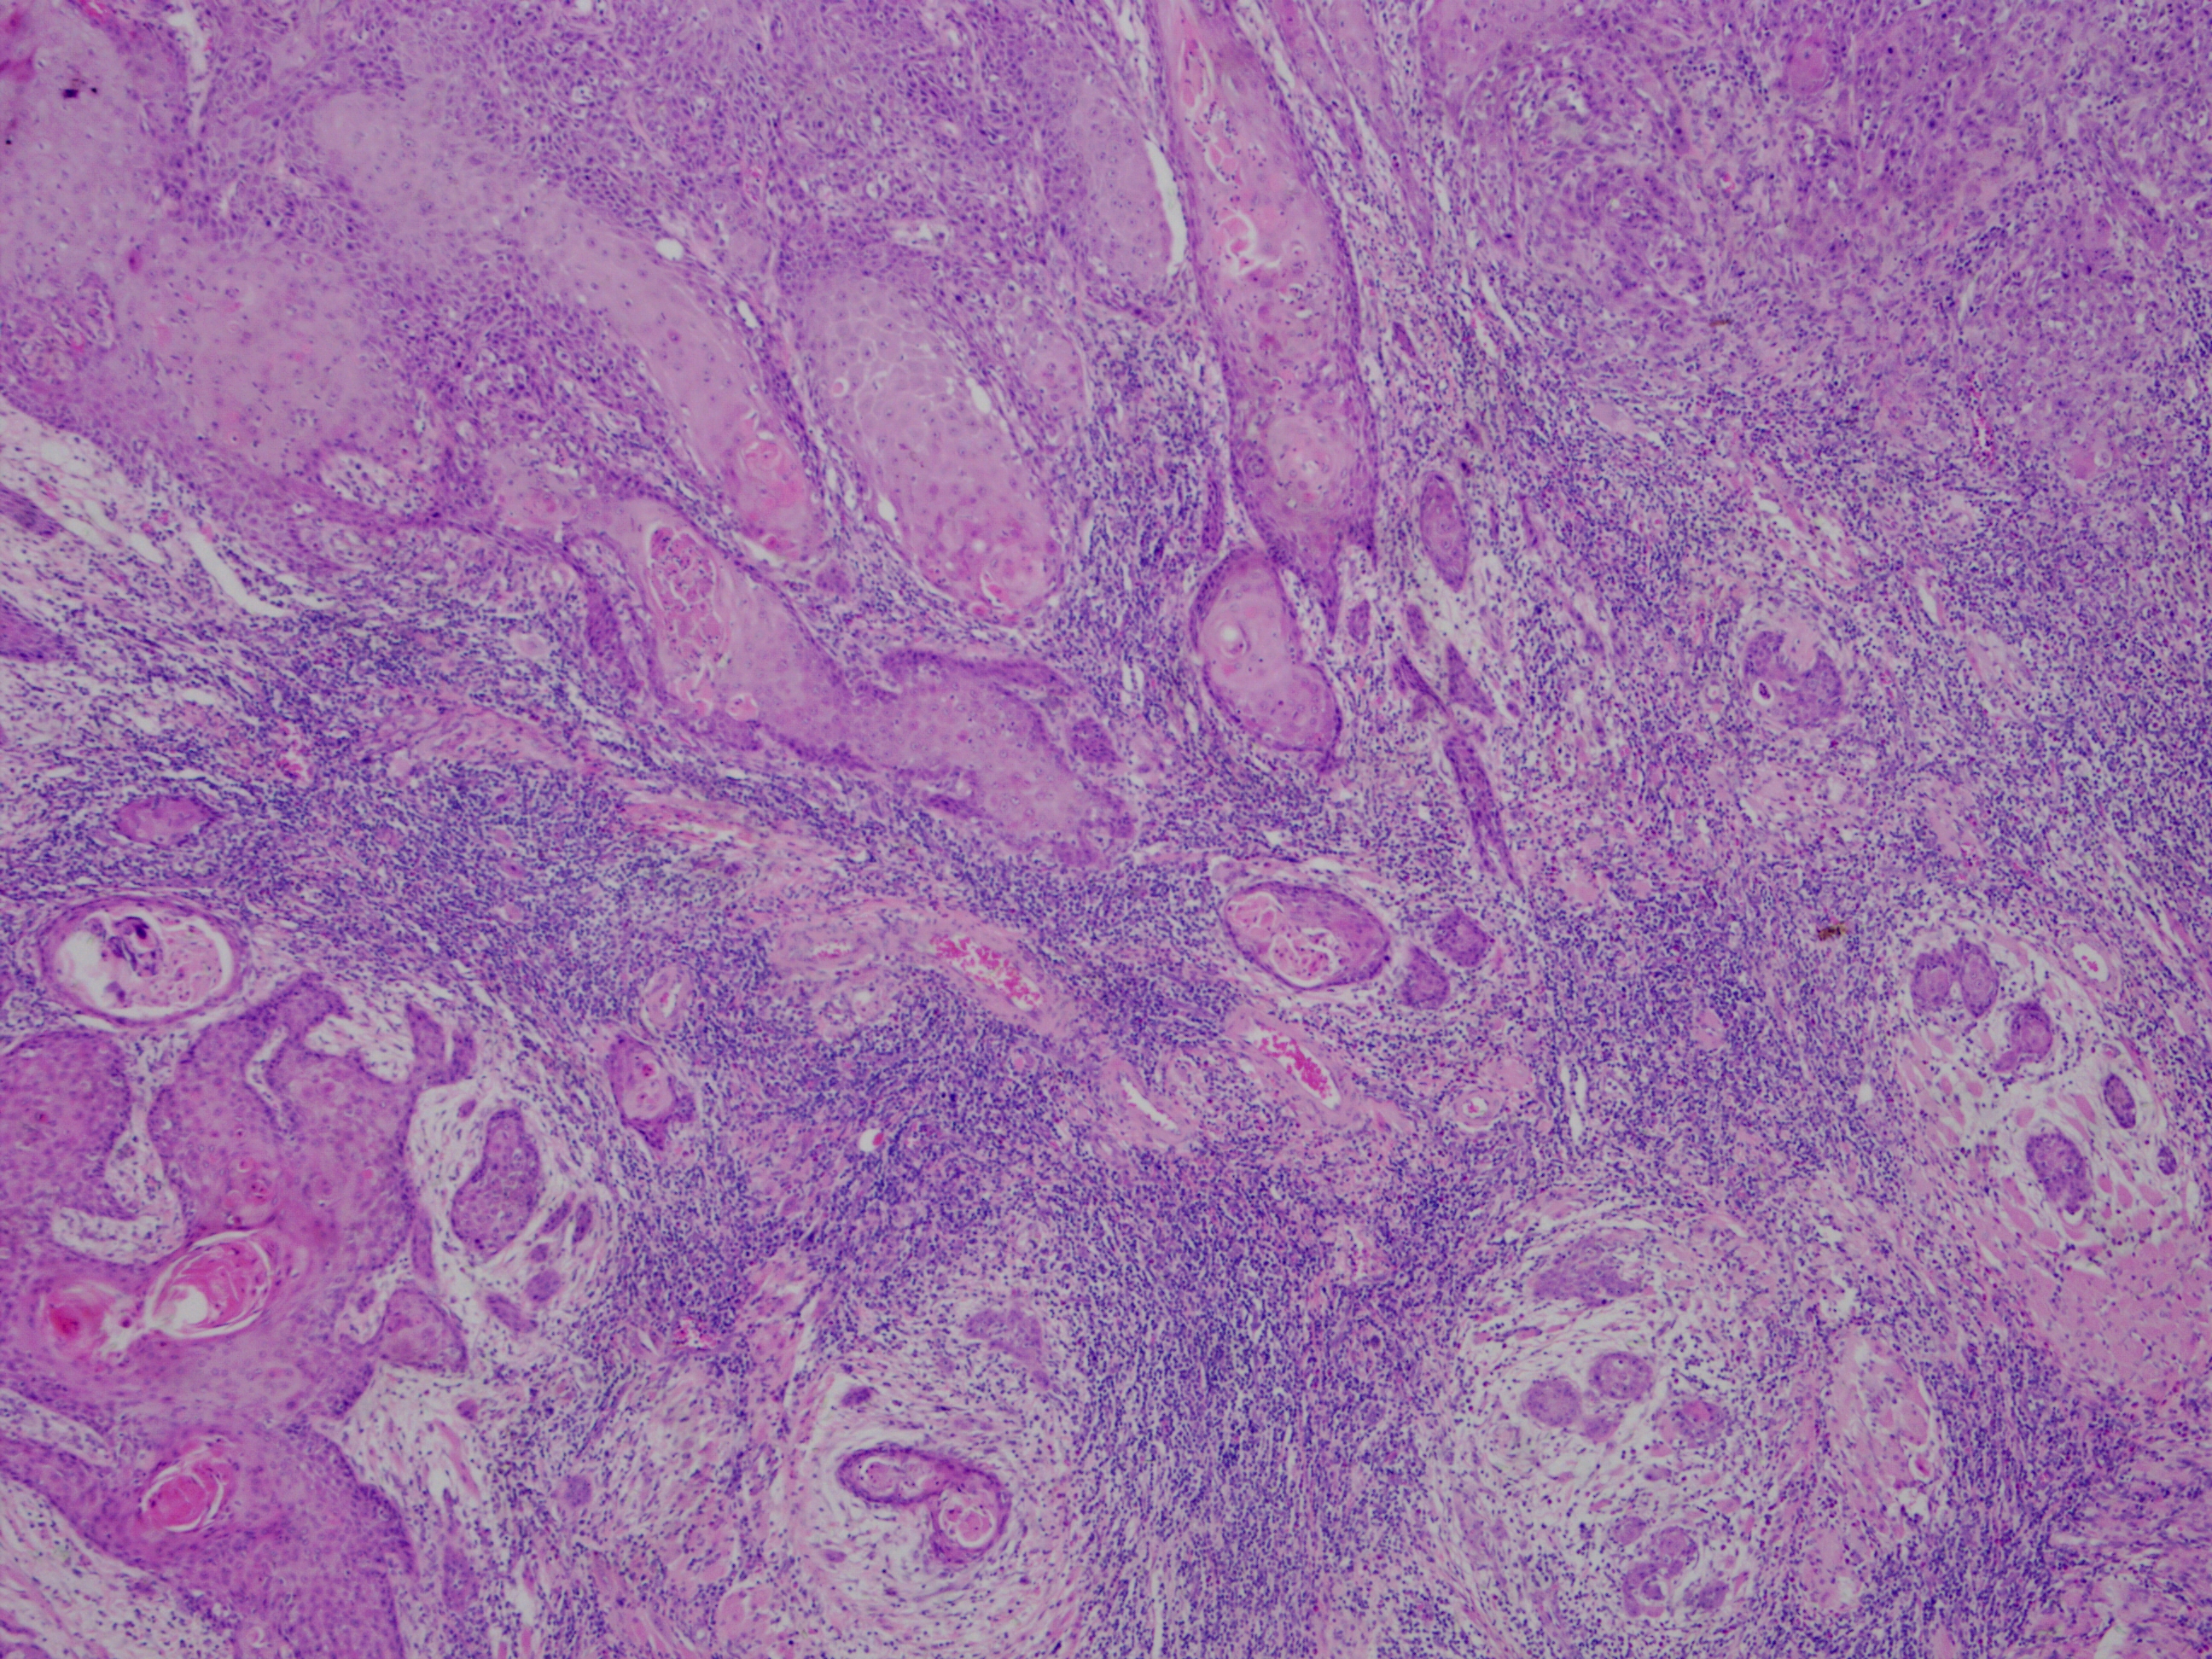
Figure 1. H&E, 4x objective.
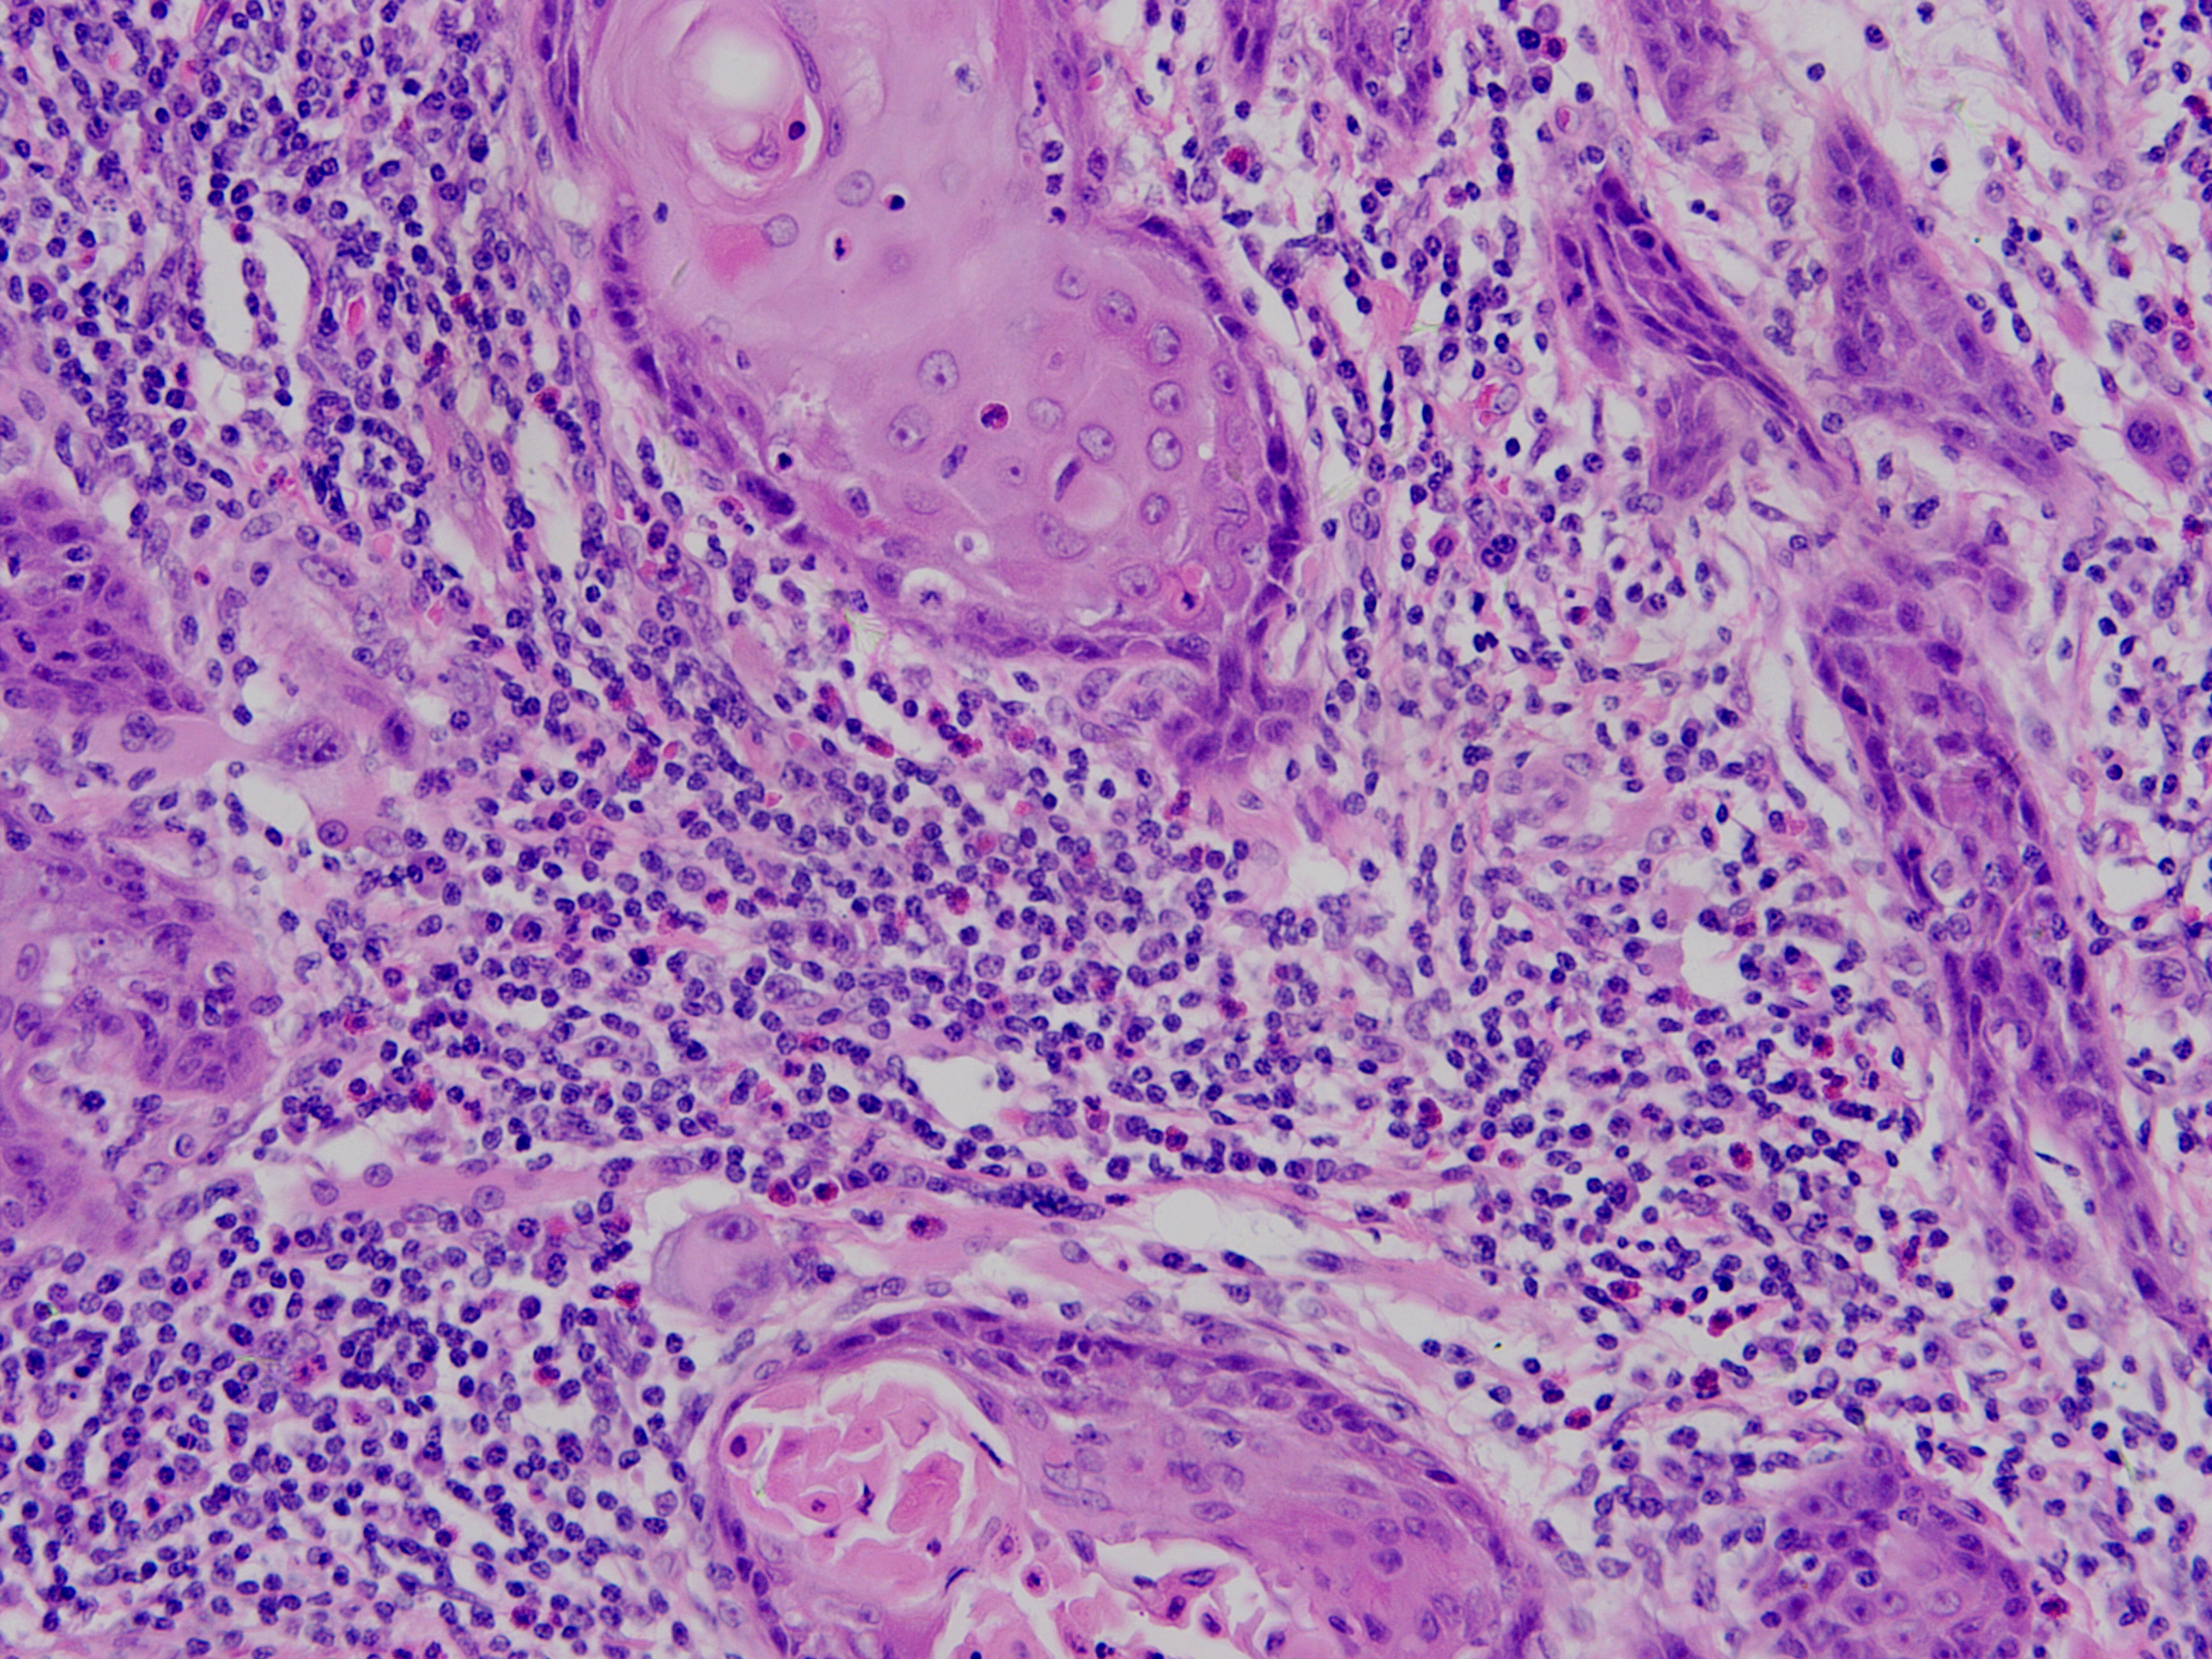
Figure 2. H&E, 20x objective.
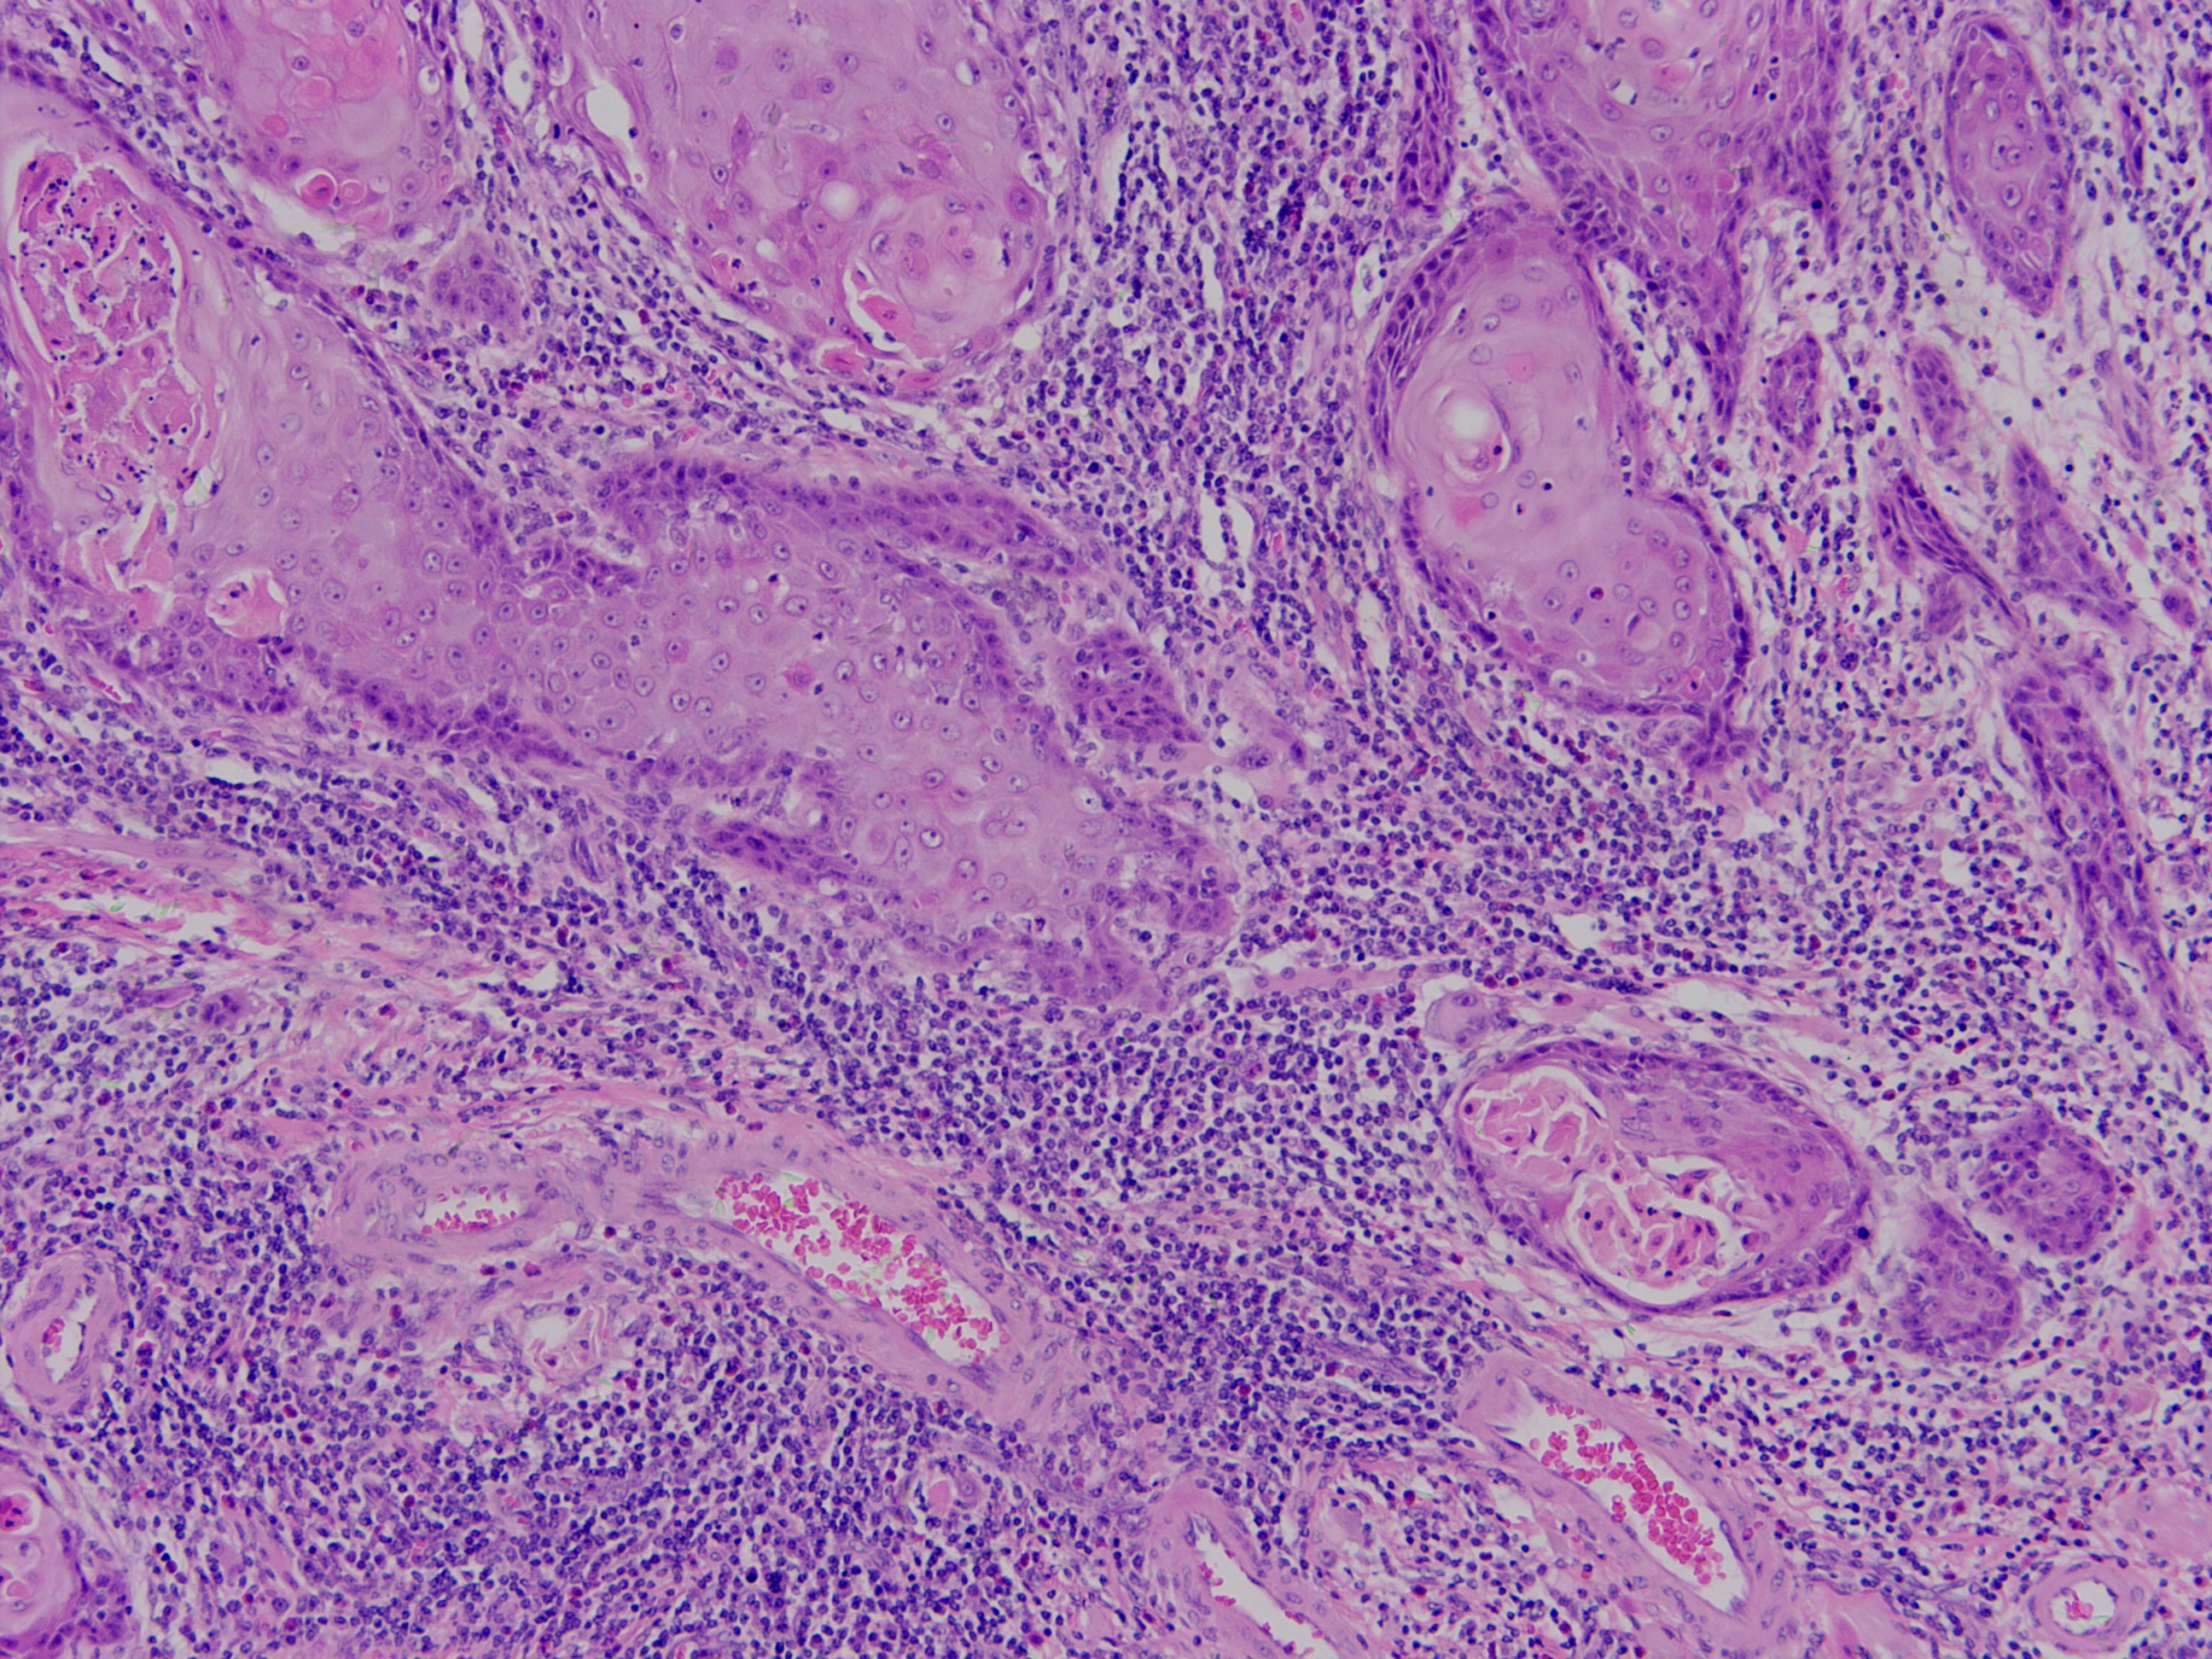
Figure 3. H&E, 10x objective.
Paraffin section from the tongue, H&E: three views of one area from the central part of the tumor.
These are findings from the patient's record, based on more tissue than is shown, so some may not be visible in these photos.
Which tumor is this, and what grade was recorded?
Moderately differentiated squamous cell carcinoma of the tongue.
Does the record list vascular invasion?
No, none was recorded.
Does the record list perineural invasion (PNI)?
Yes.
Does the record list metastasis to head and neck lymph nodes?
Yes.
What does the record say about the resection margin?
Clear of tumor.